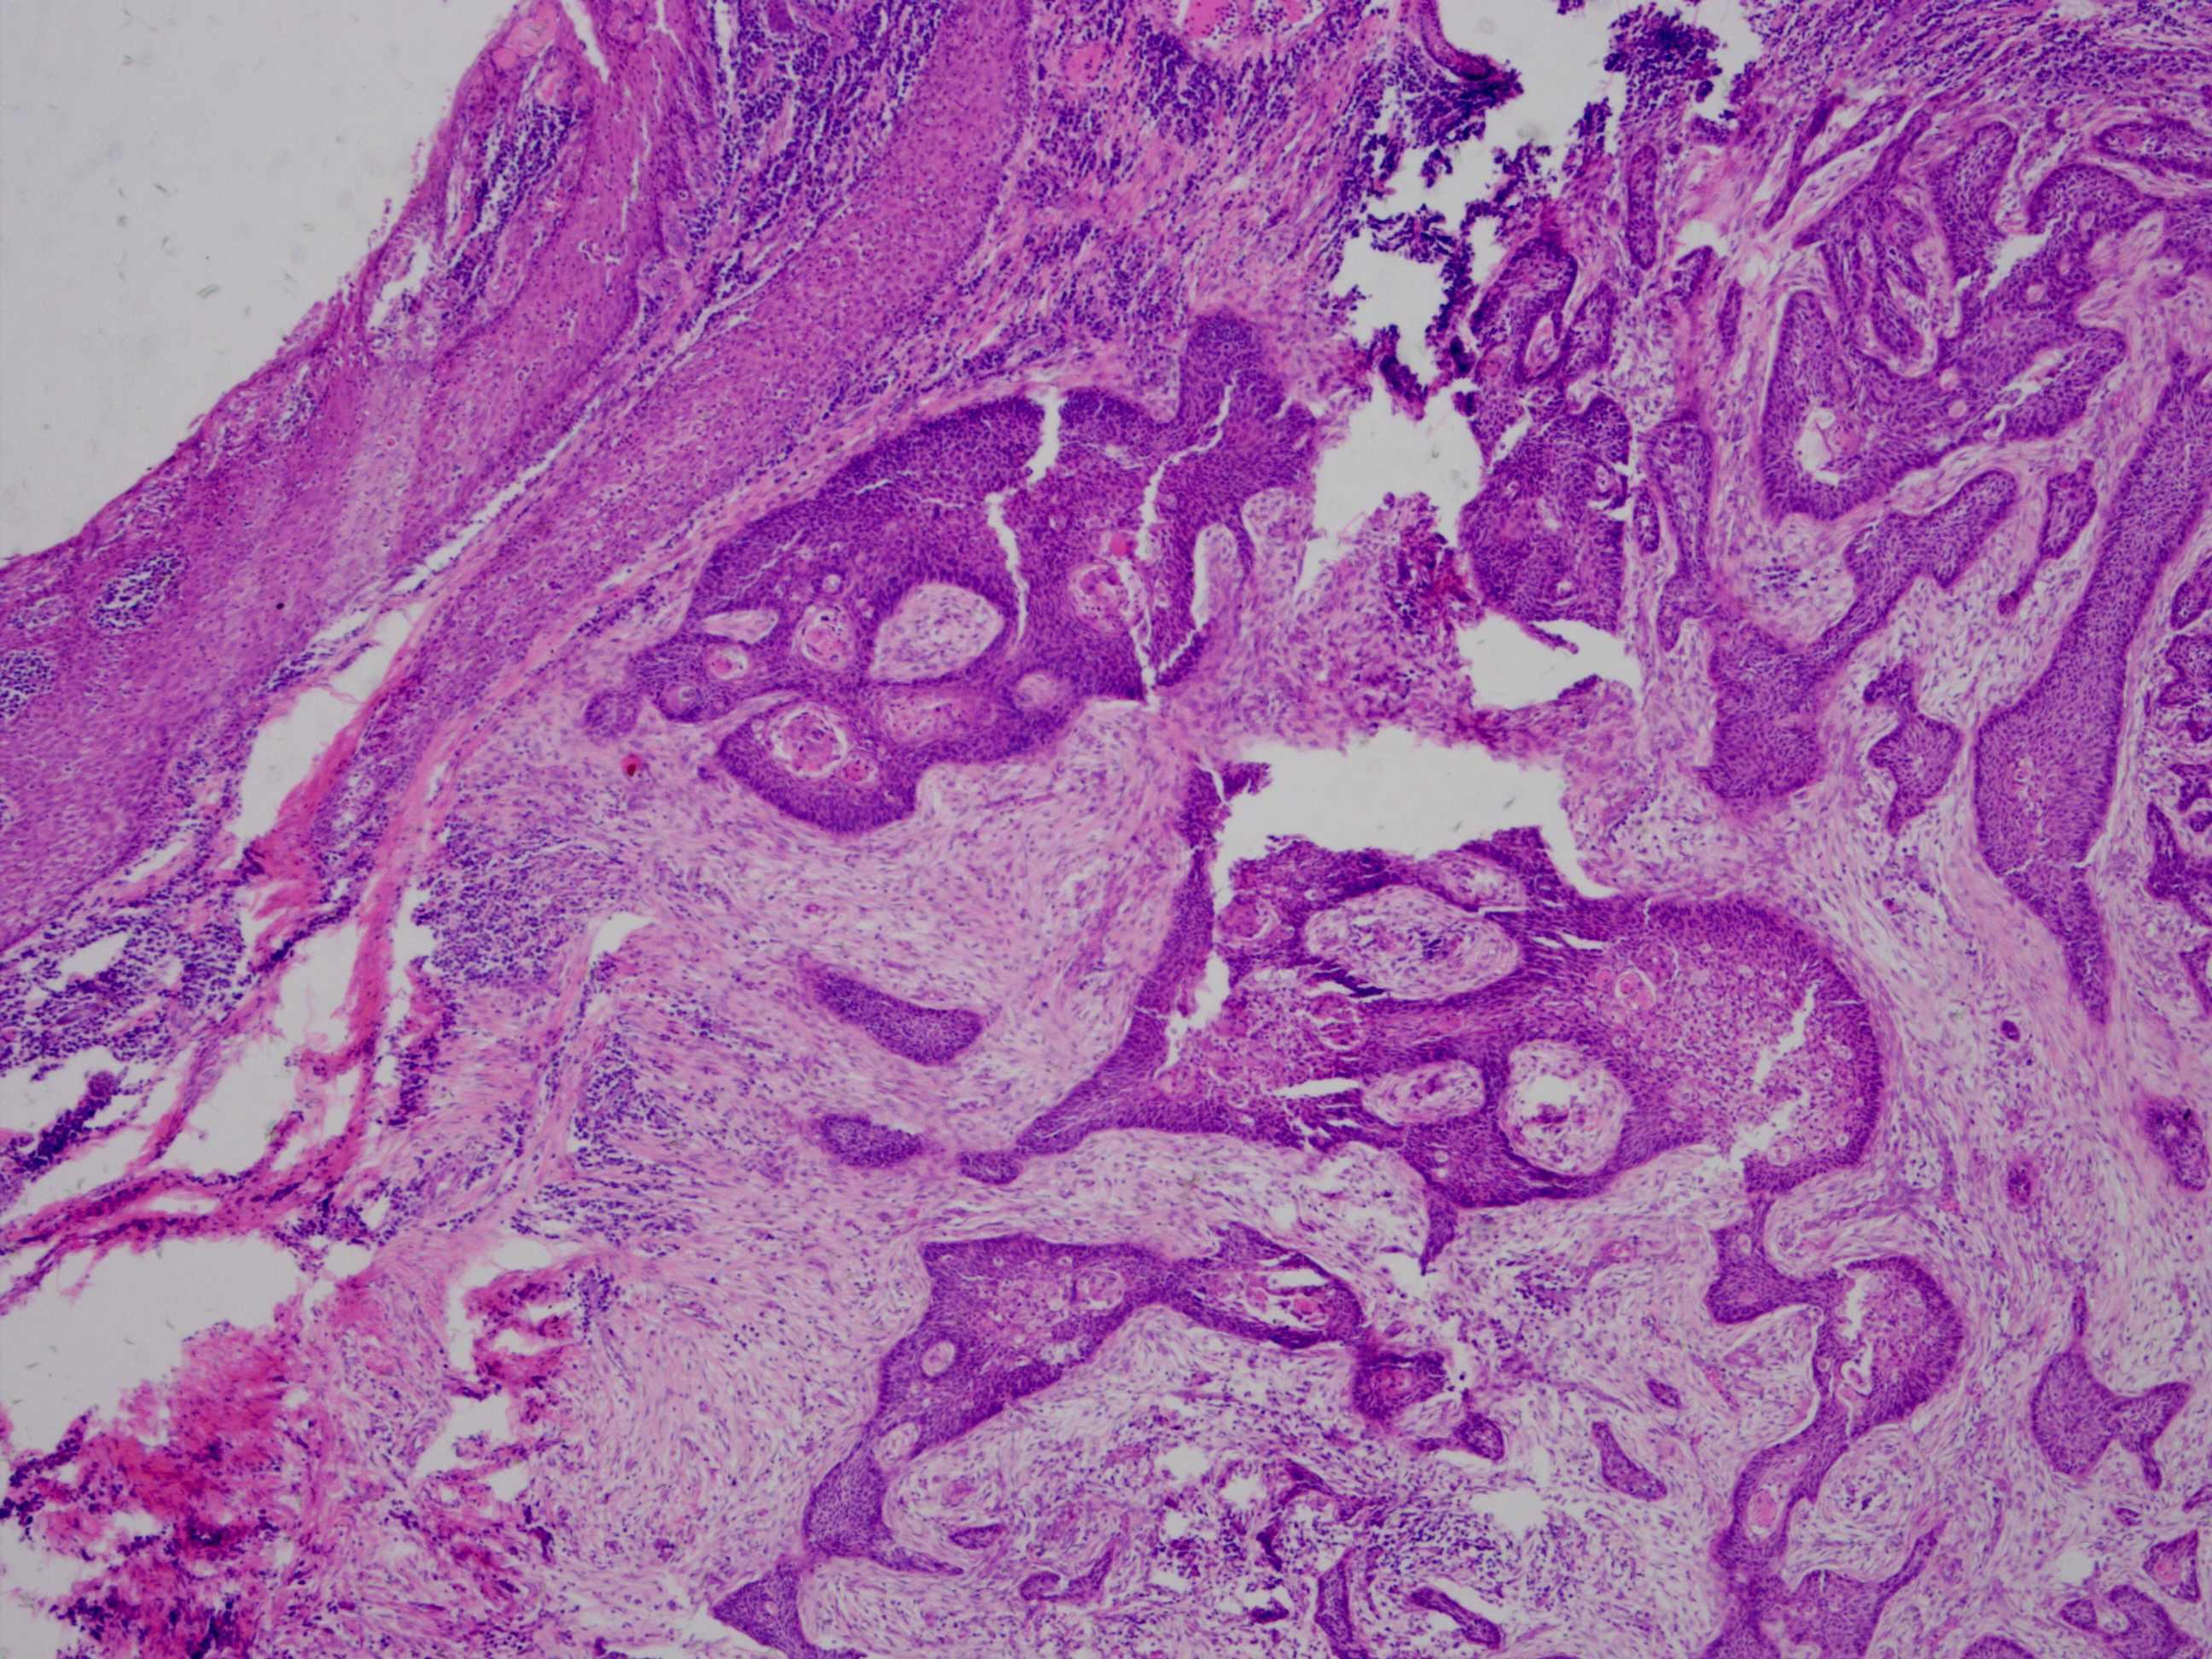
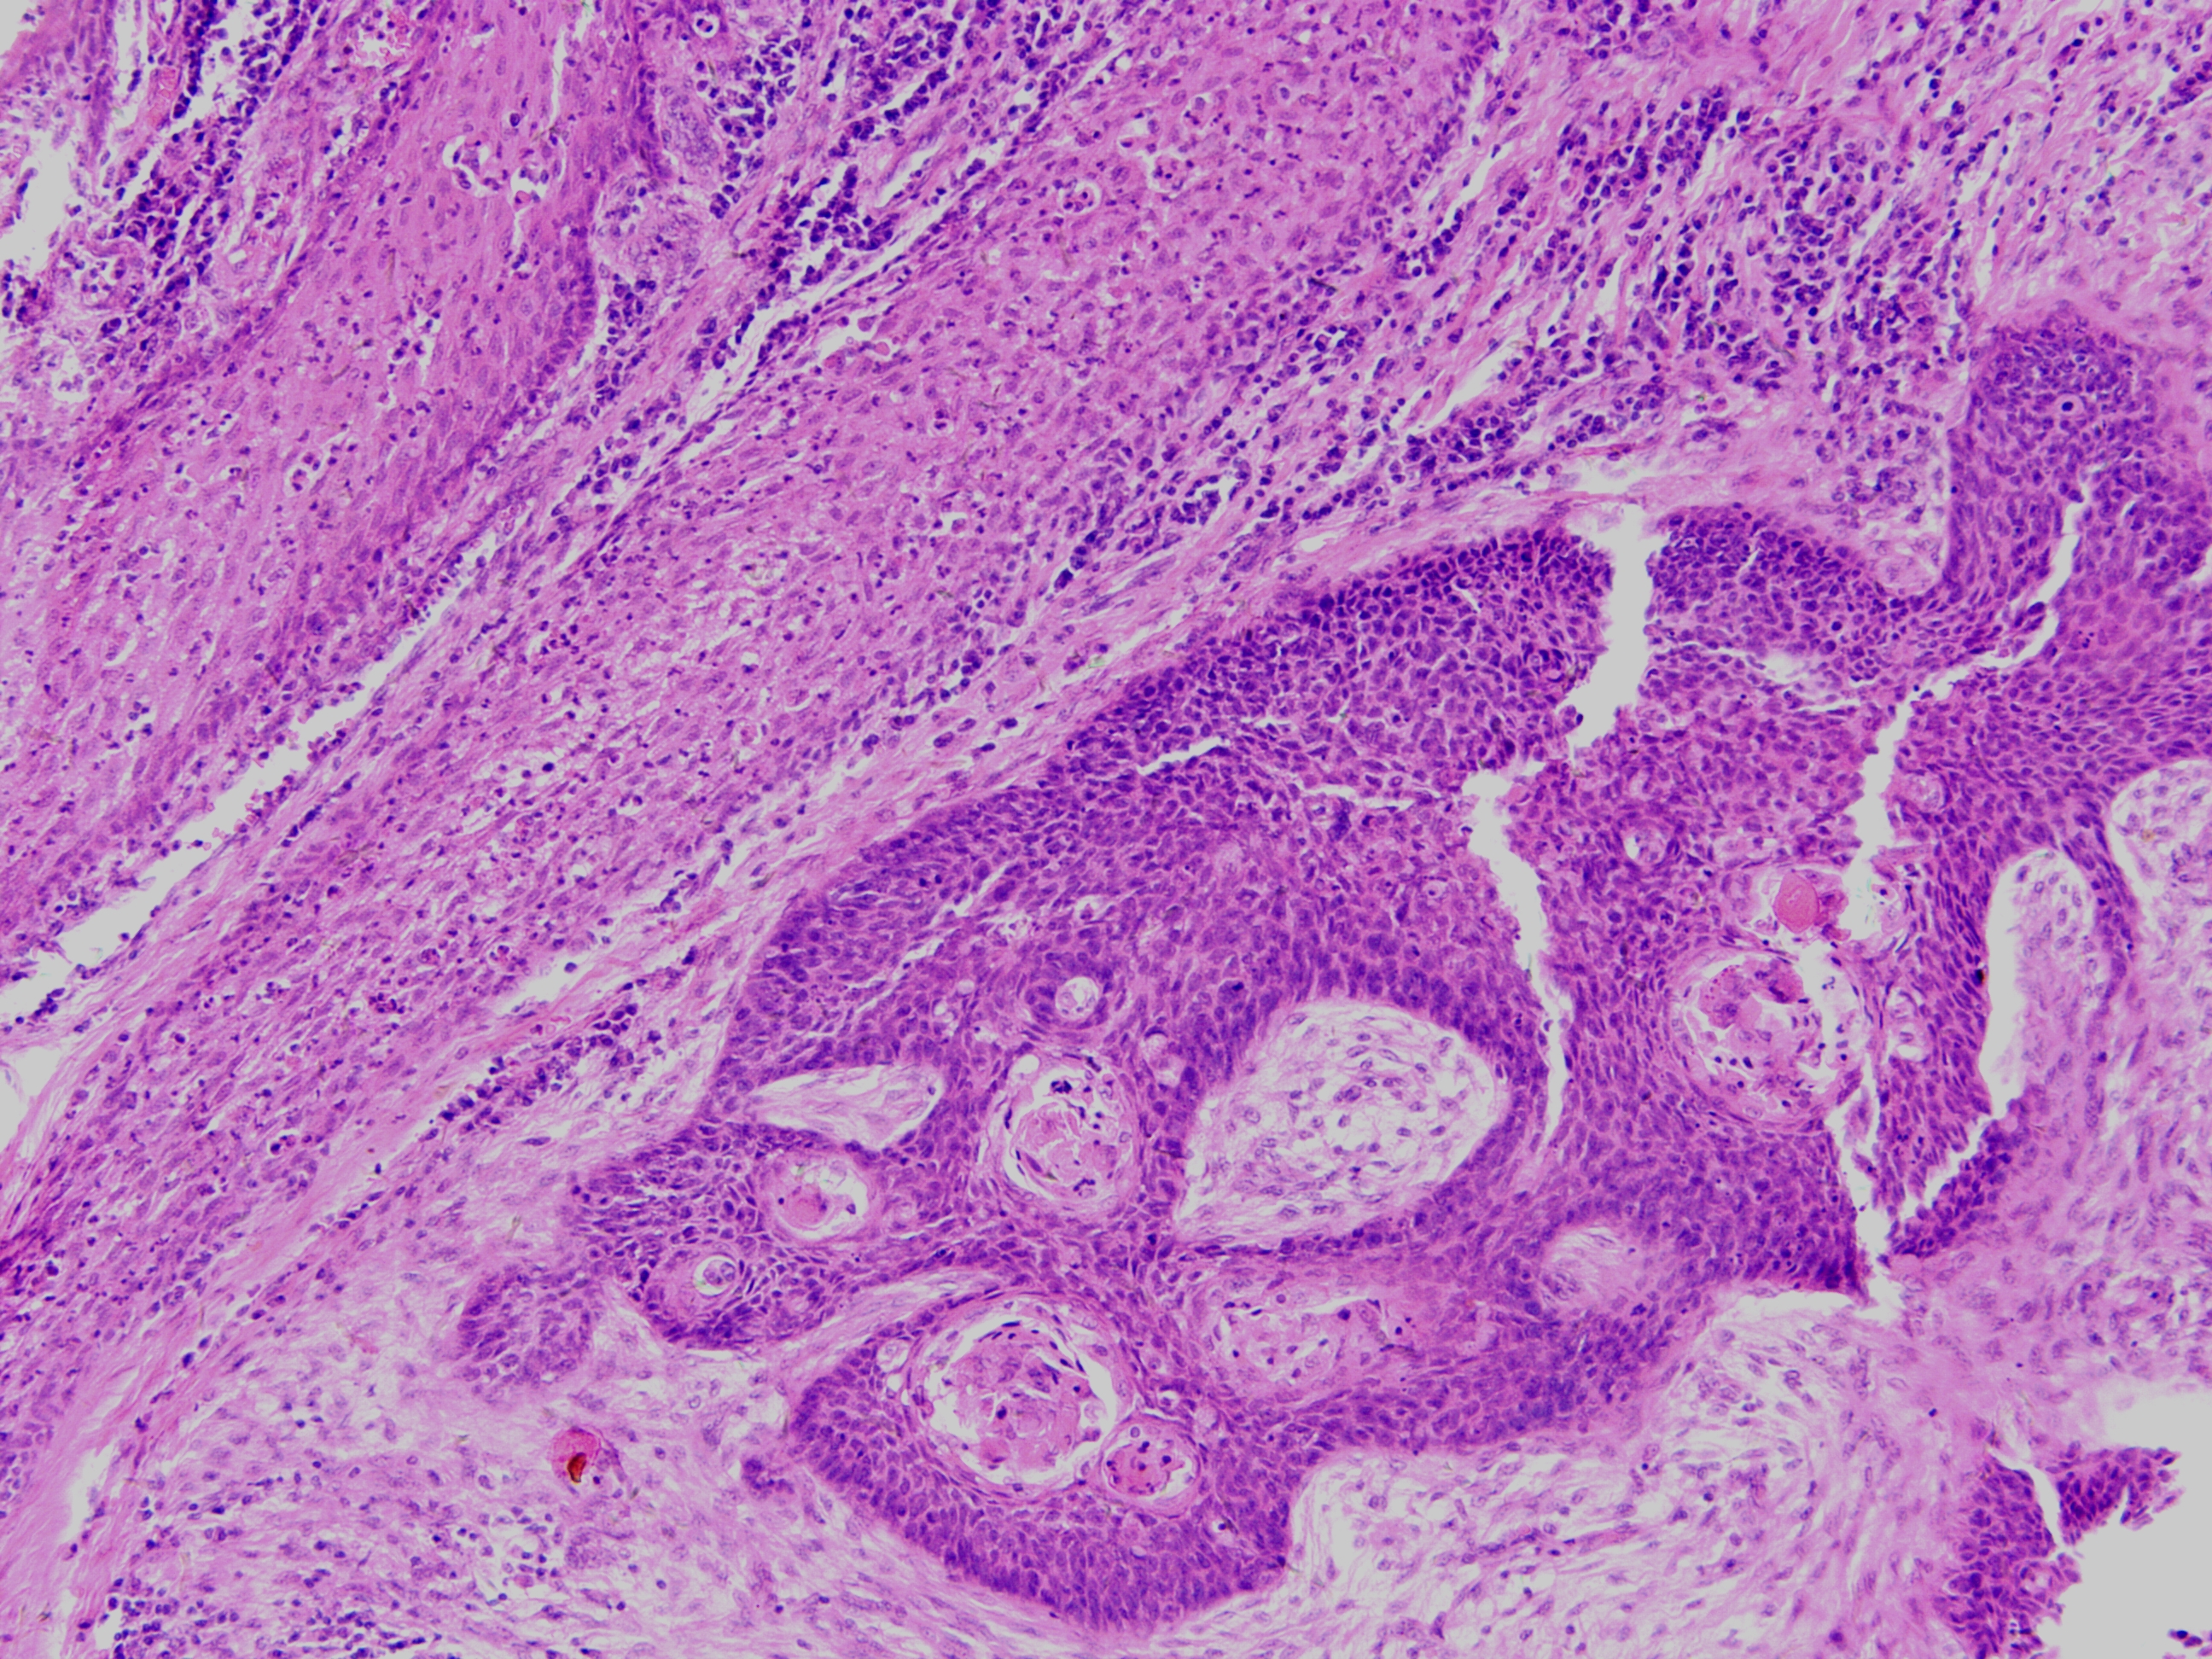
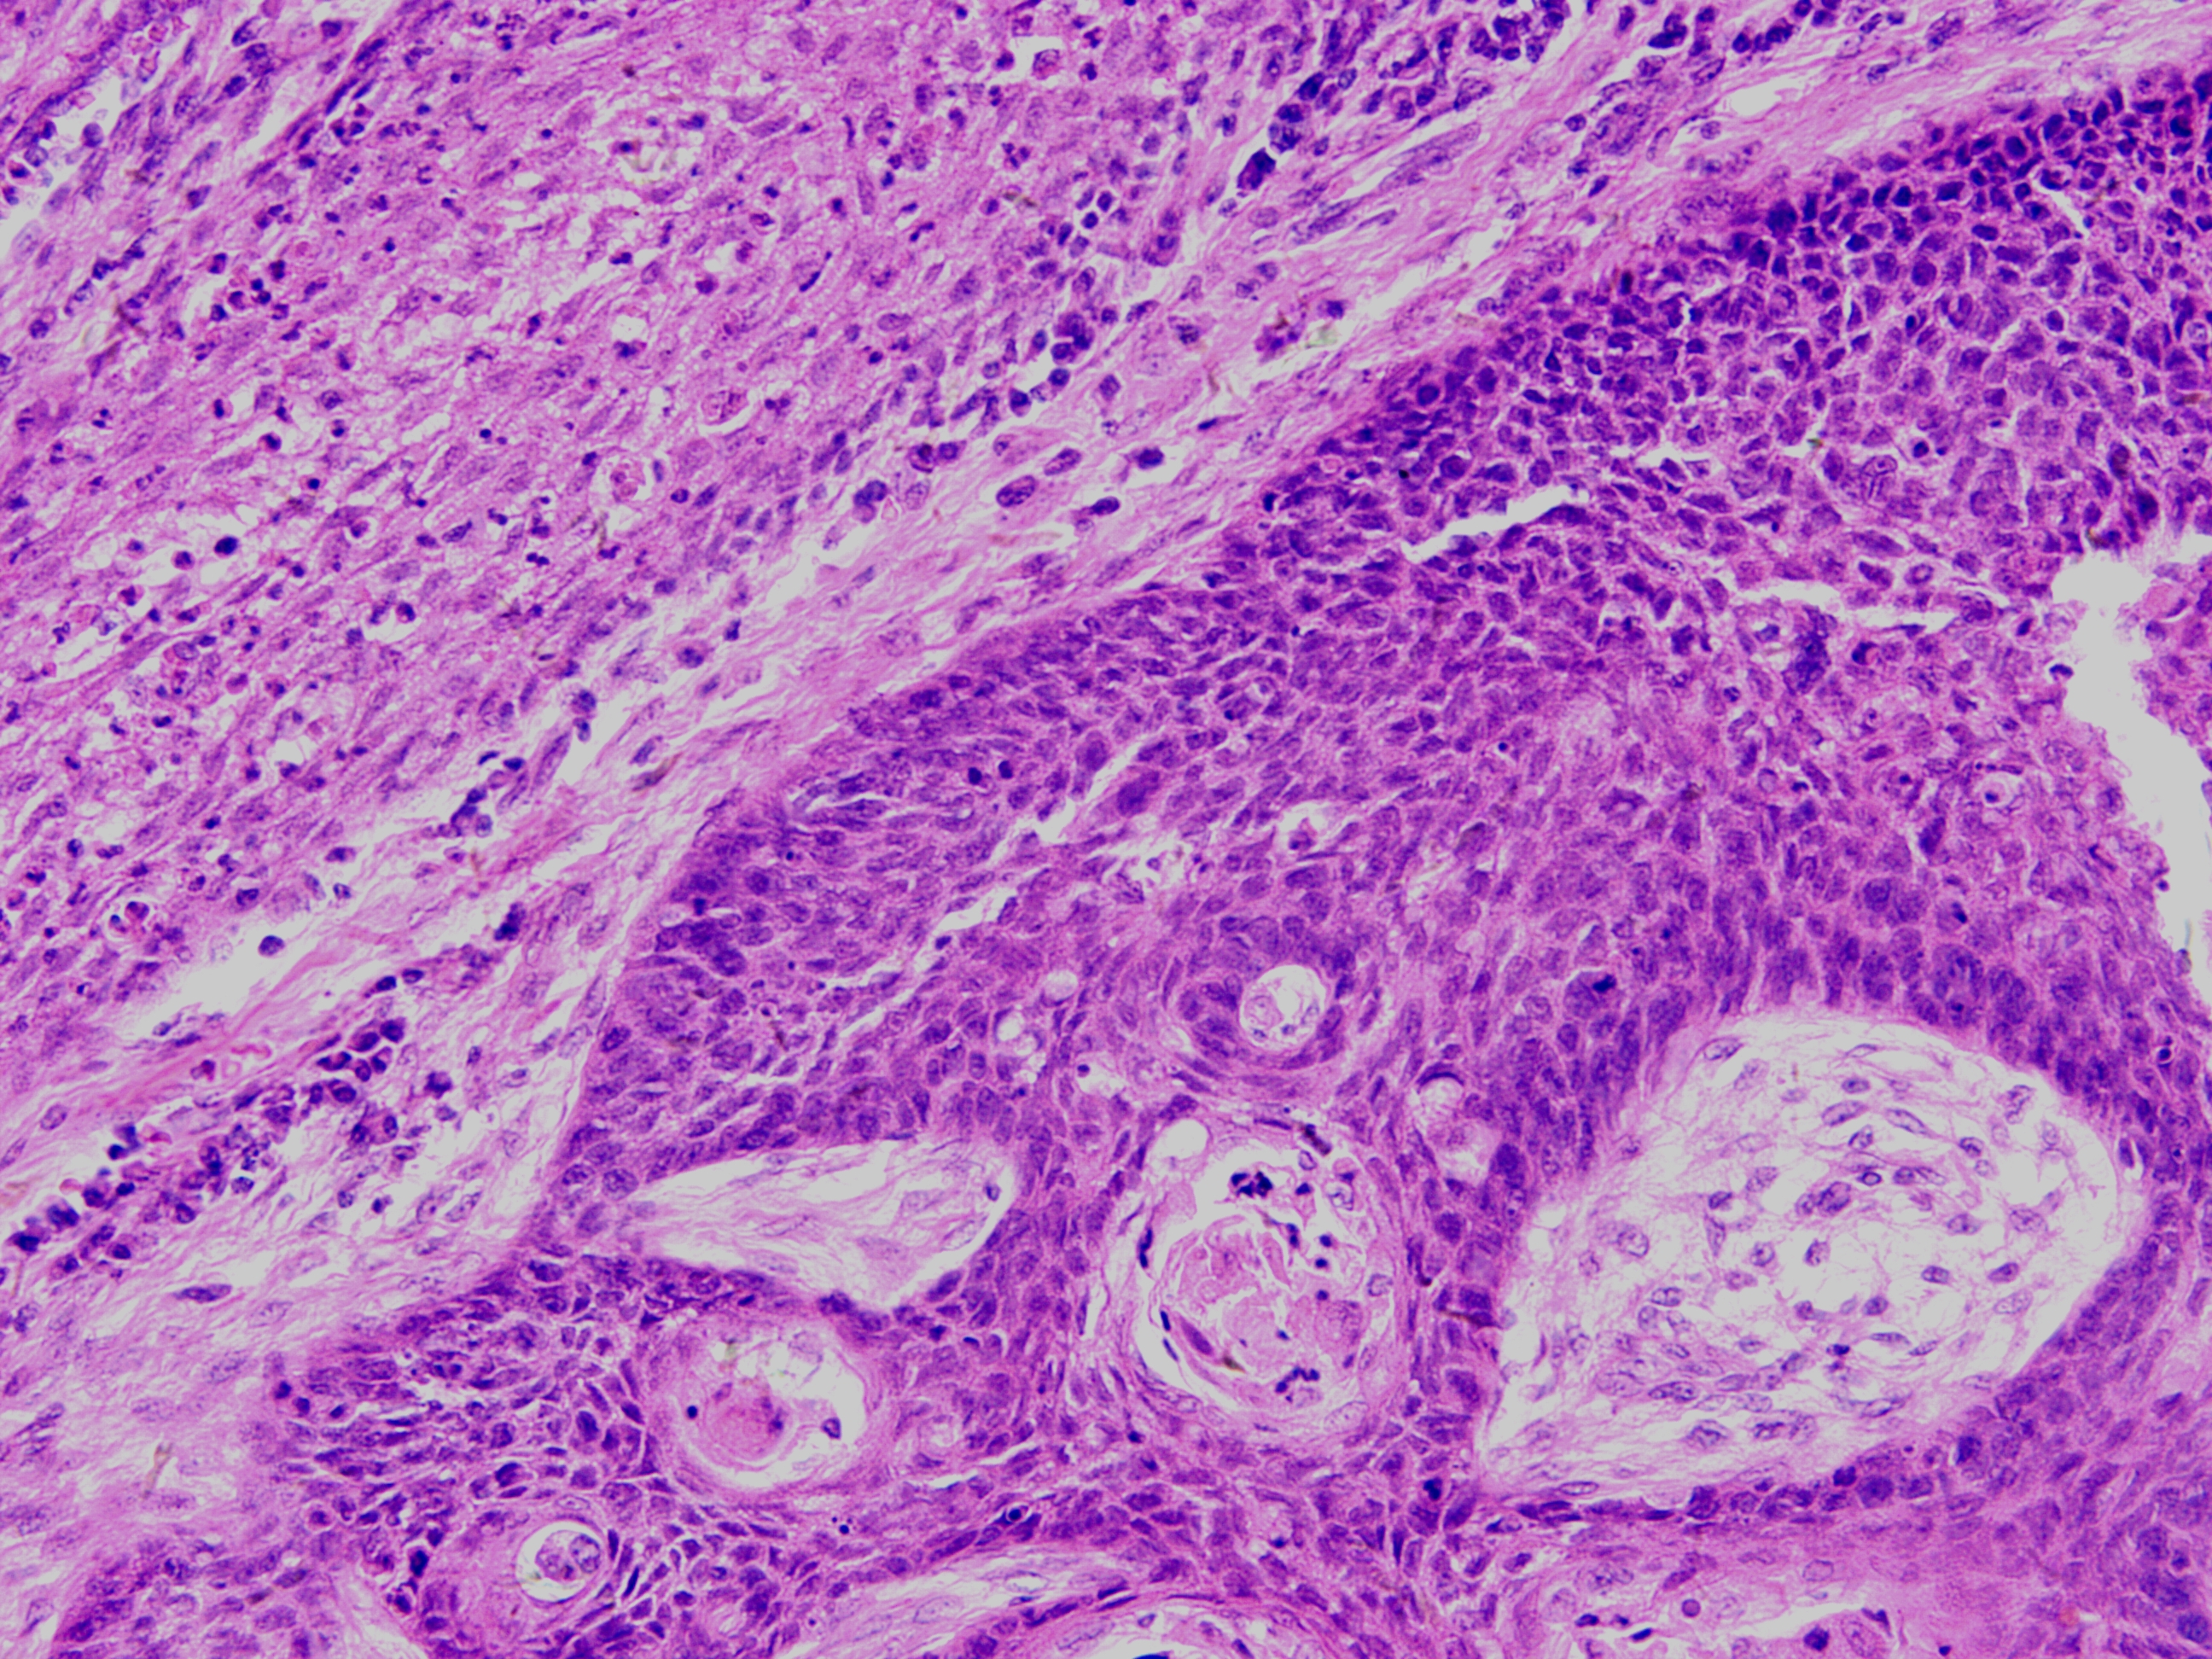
Histology of a lesion of the floor of the mouth (H&E). The pathologist photographed the tumor at original magnifications of x40, x100 and x200, in that order.
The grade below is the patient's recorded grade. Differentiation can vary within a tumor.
Diagnosis: squamous cell carcinoma
Tumor differentiation: moderately differentiated